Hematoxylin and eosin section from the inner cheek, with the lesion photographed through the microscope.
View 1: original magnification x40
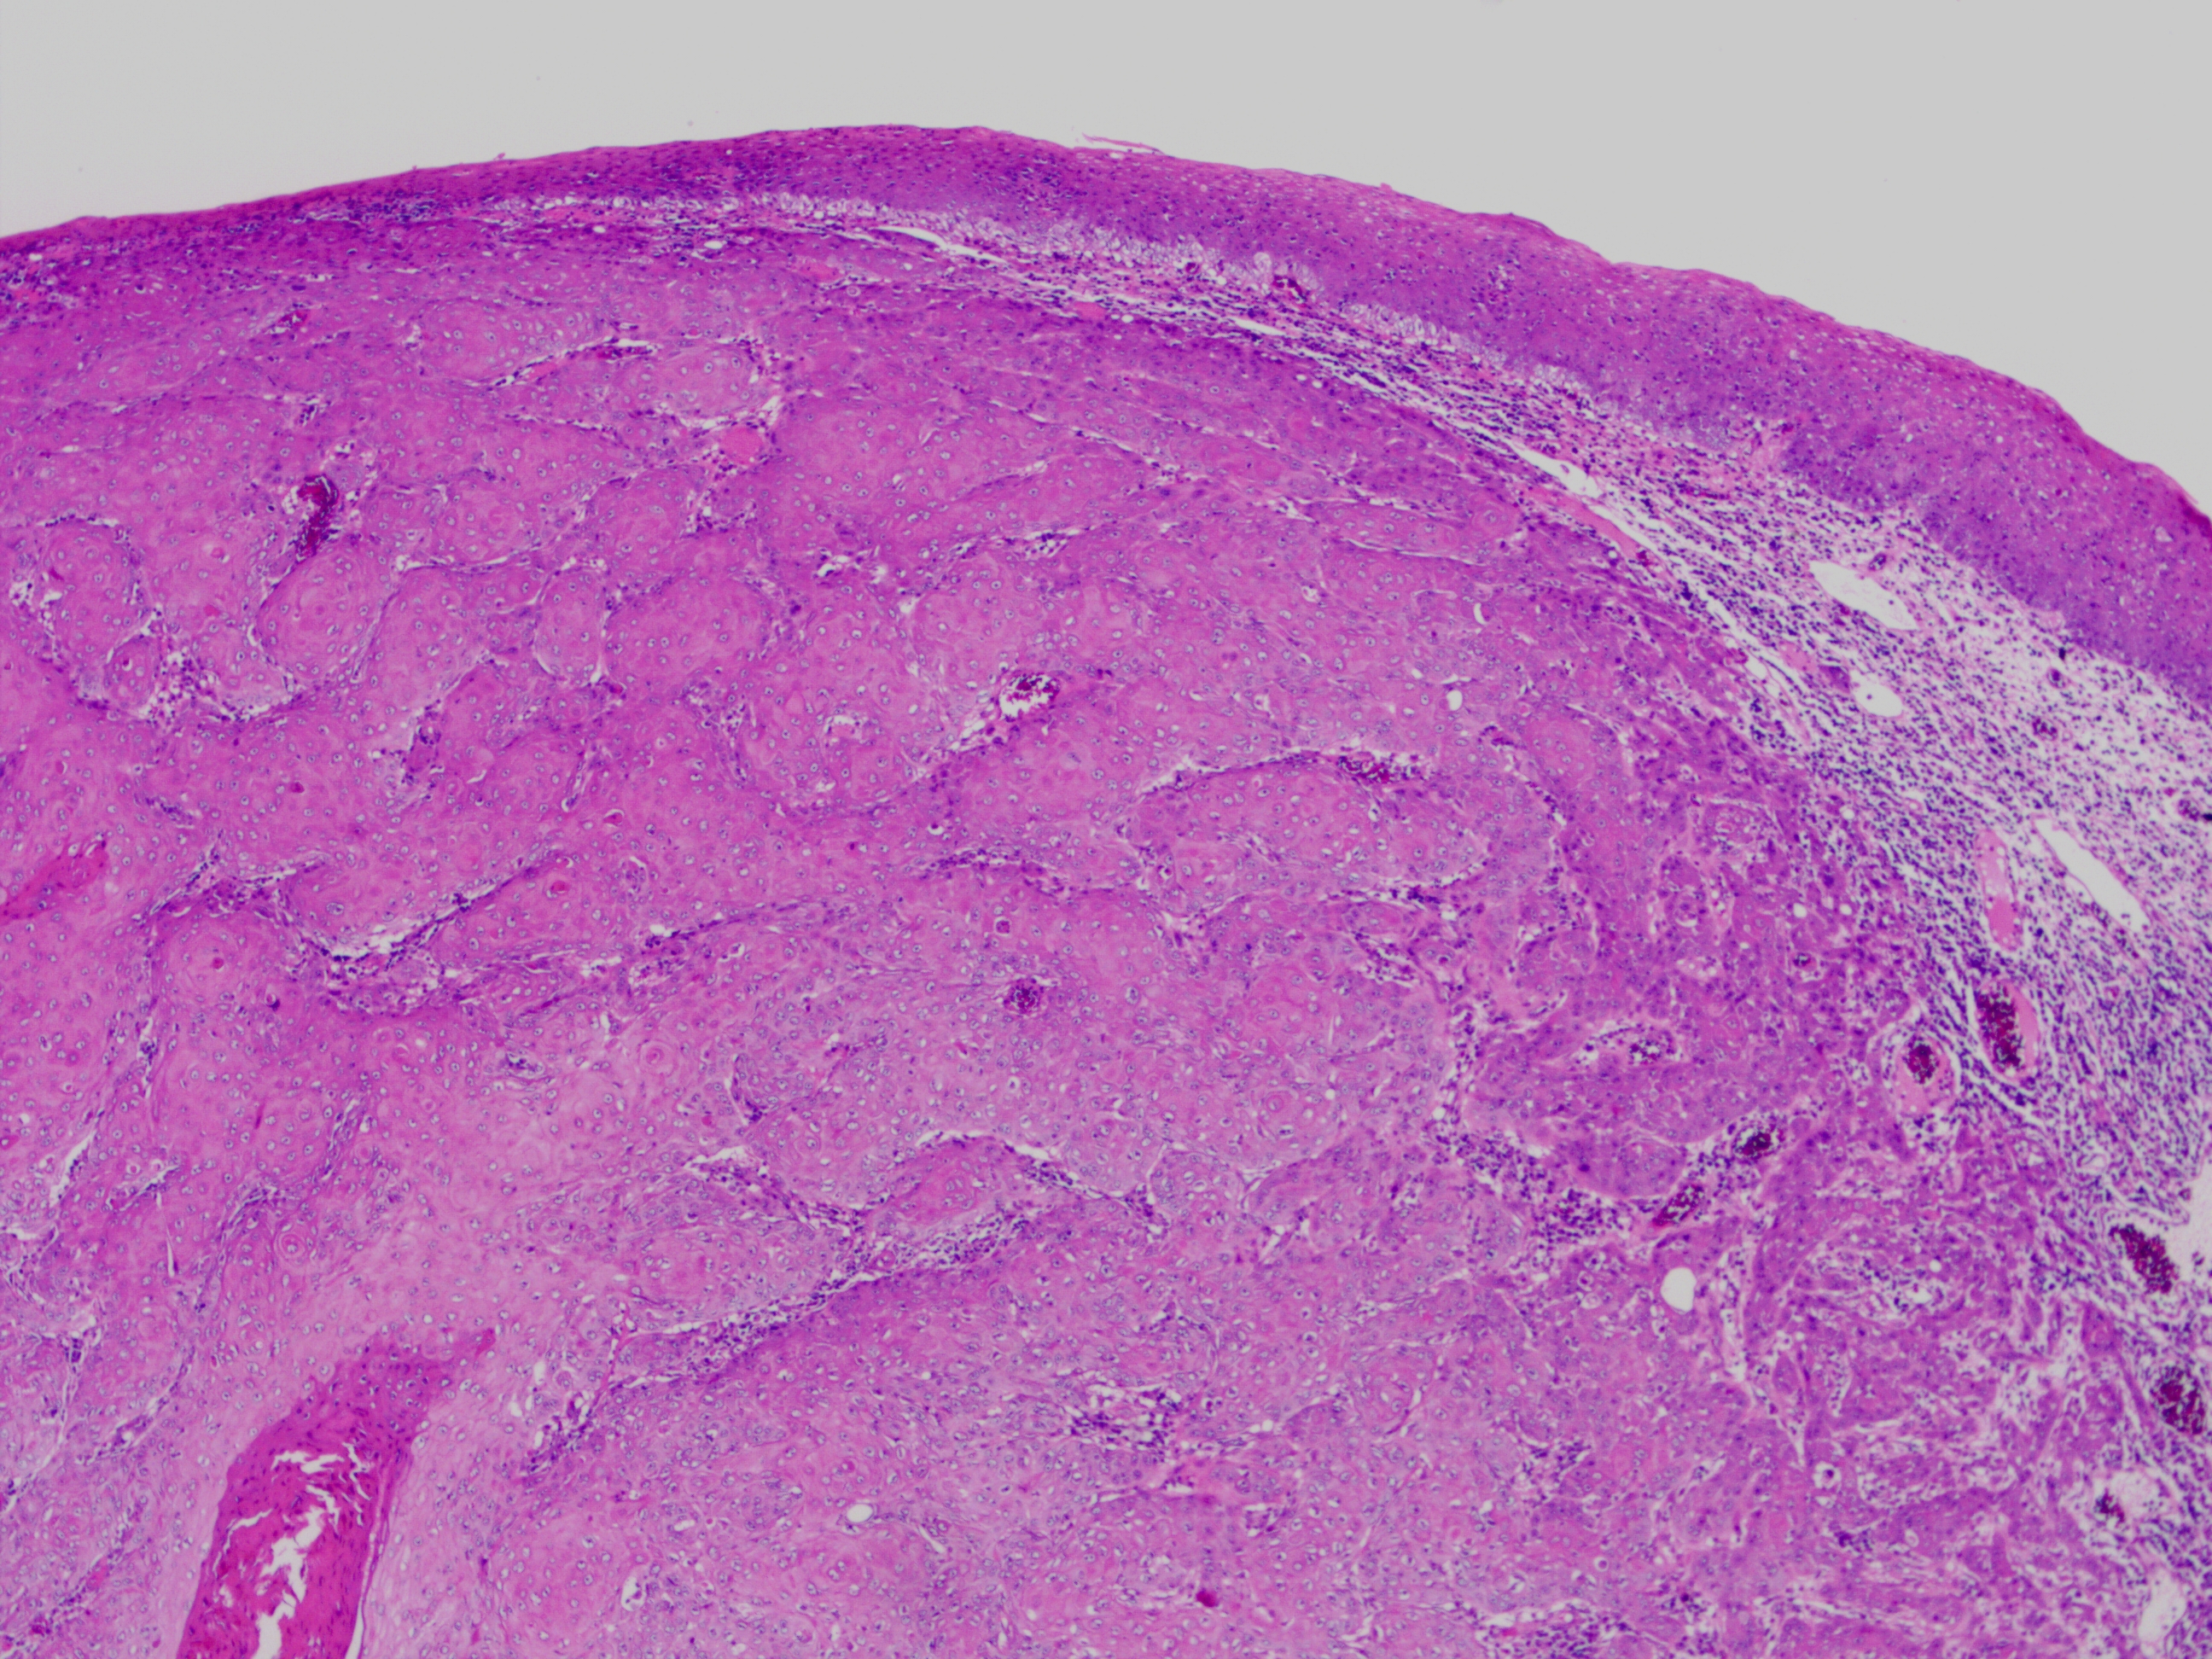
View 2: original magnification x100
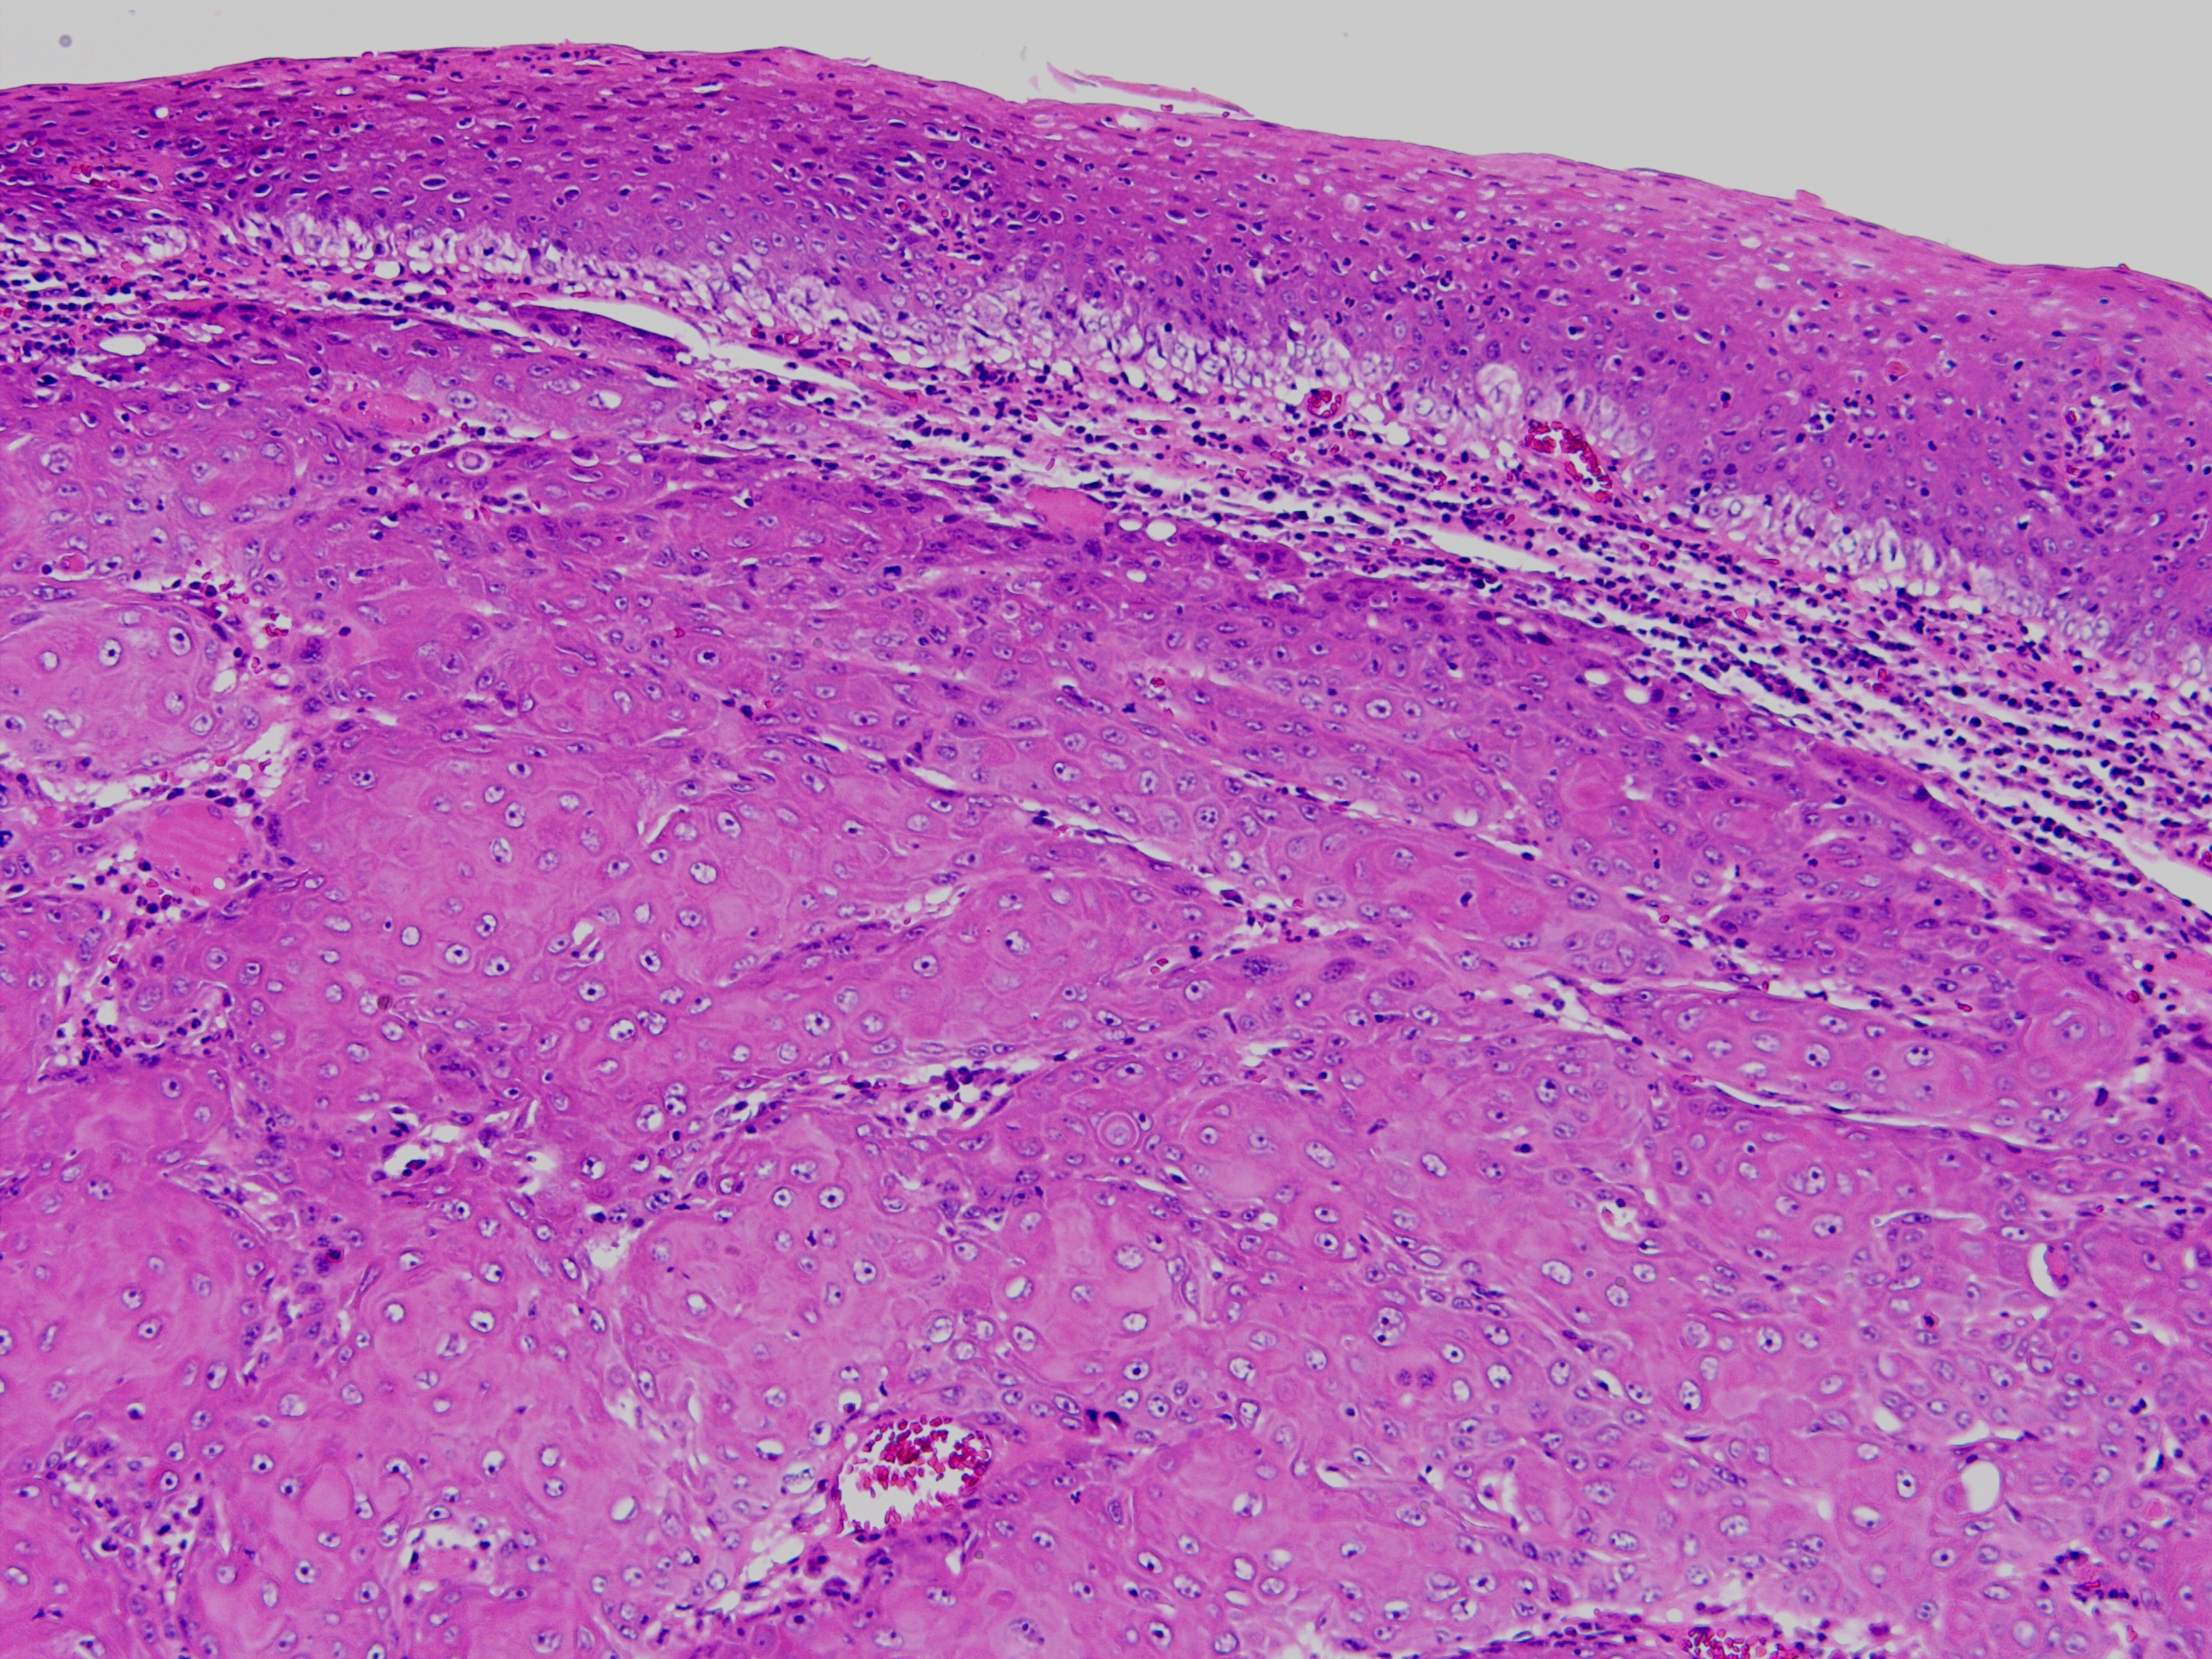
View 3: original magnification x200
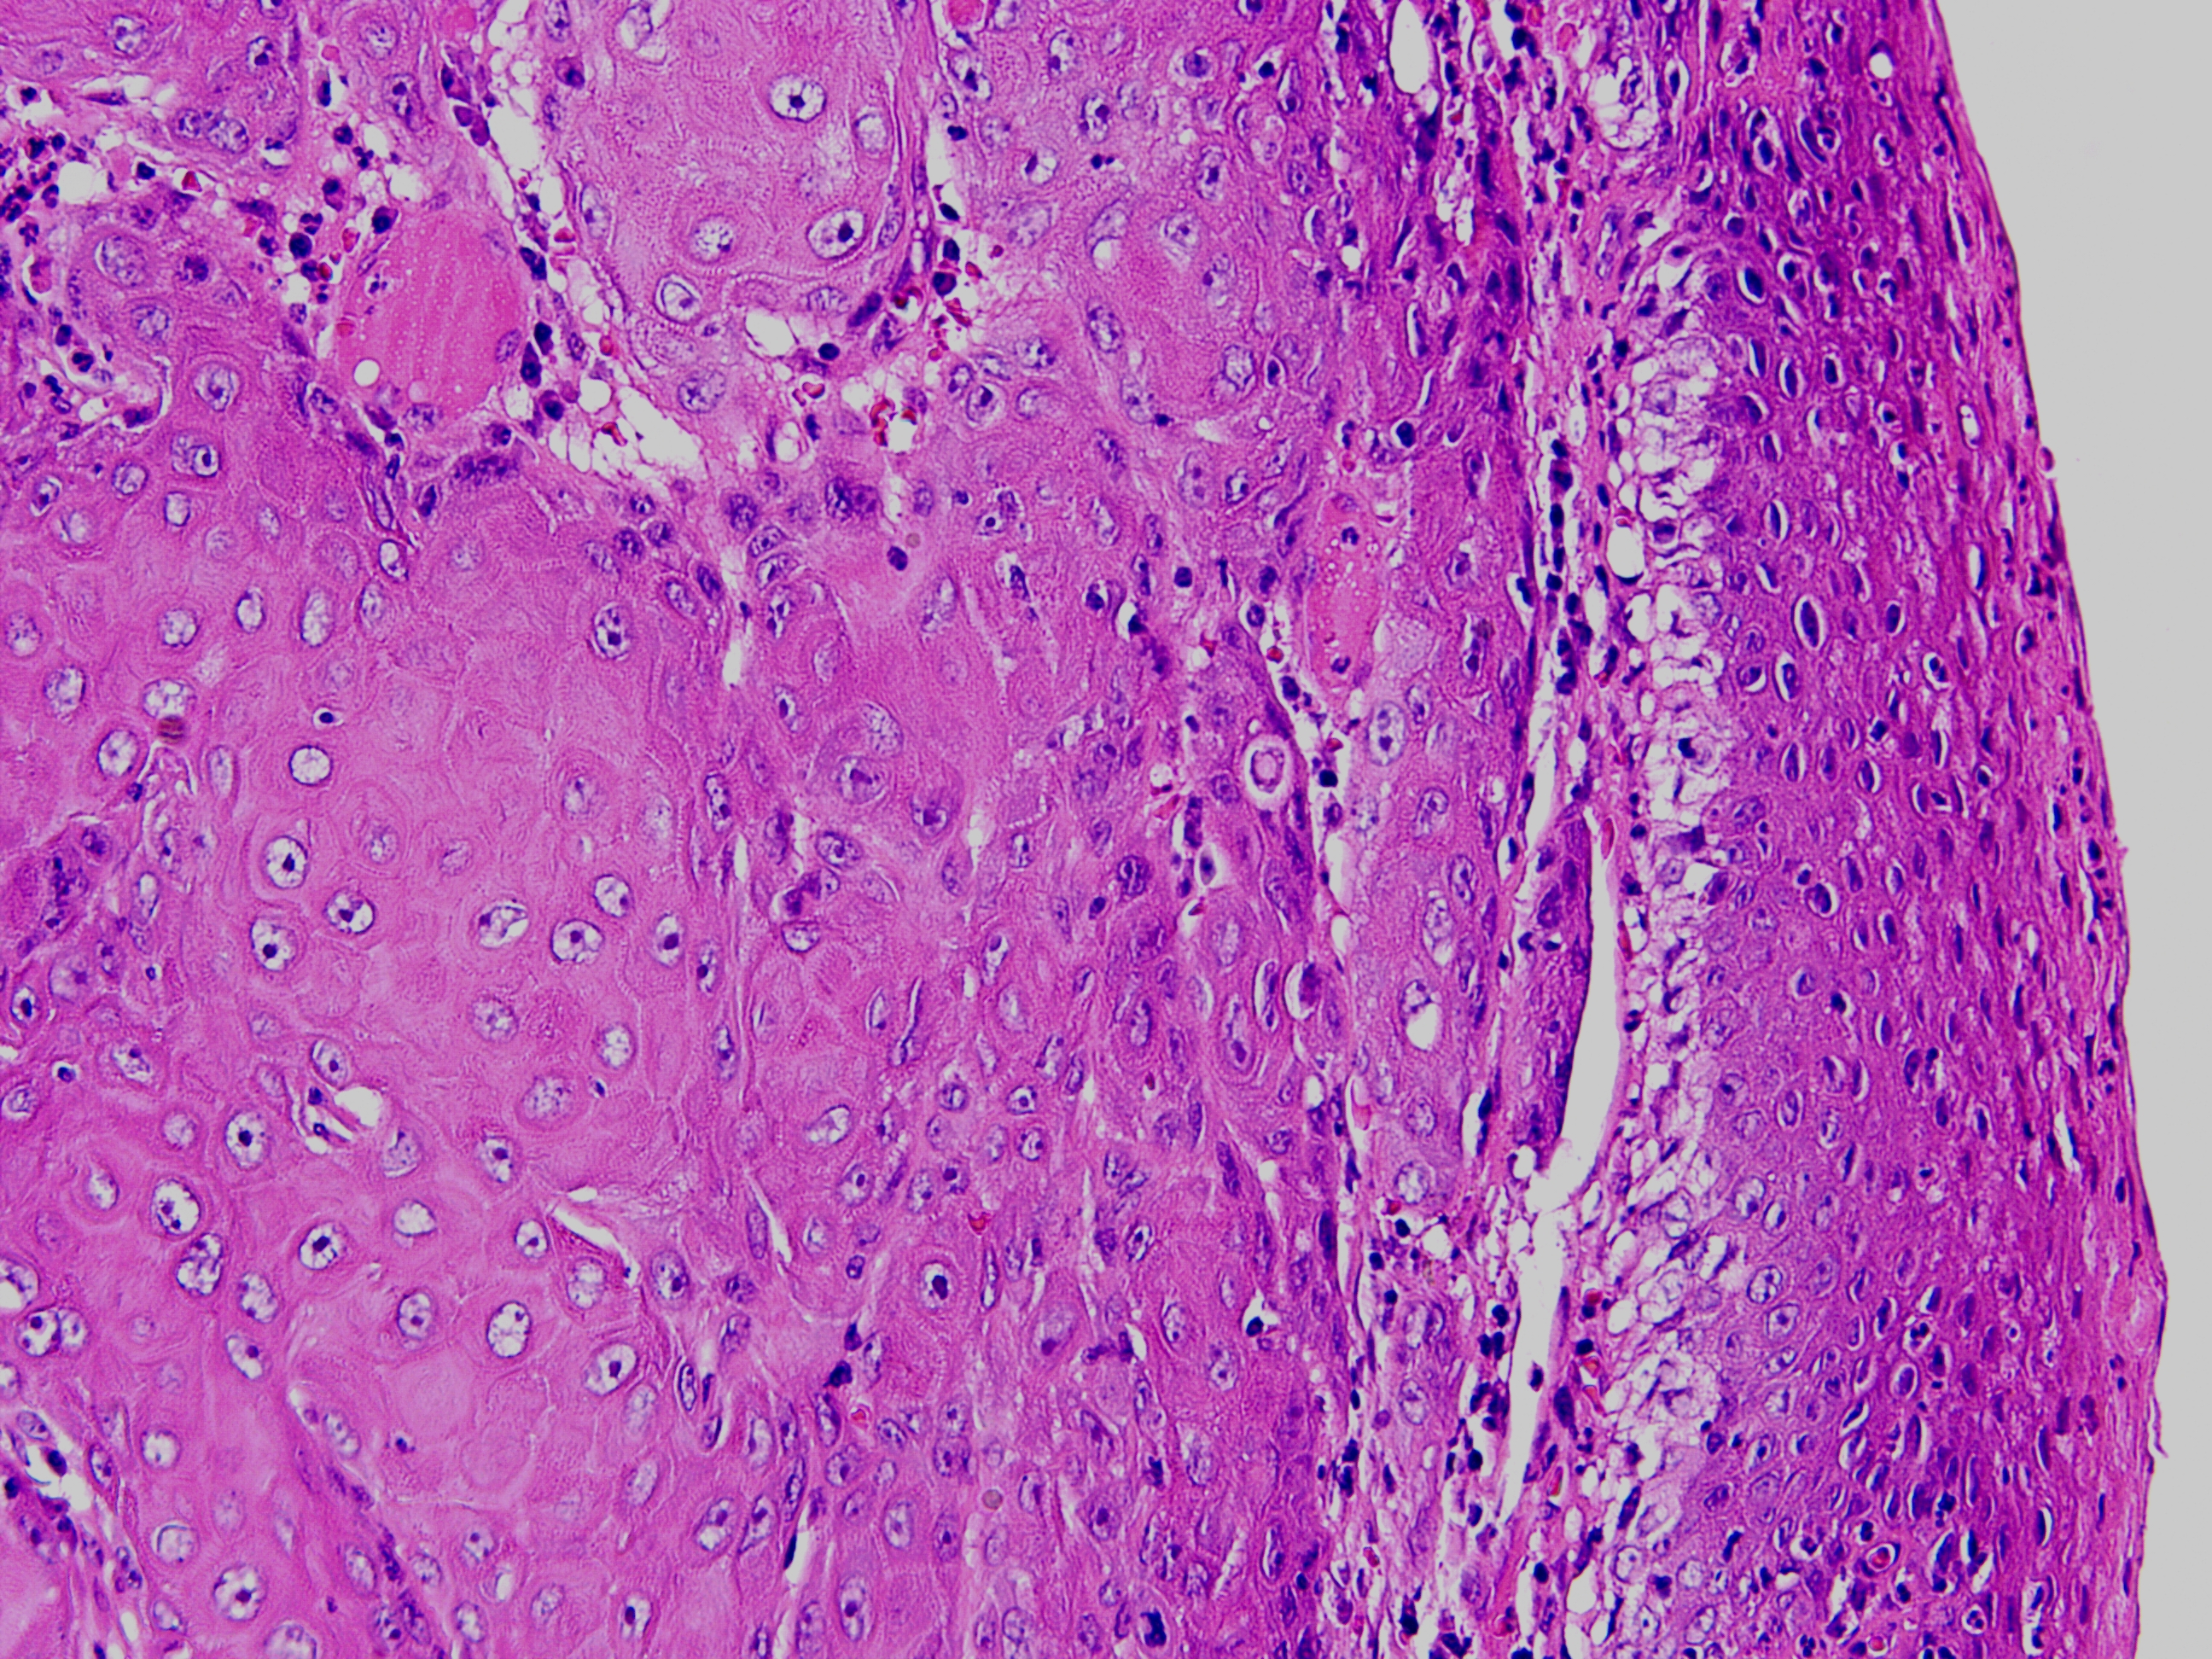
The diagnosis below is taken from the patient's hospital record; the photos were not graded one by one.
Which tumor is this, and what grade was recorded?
Oral squamous cell carcinoma, moderately differentiated.